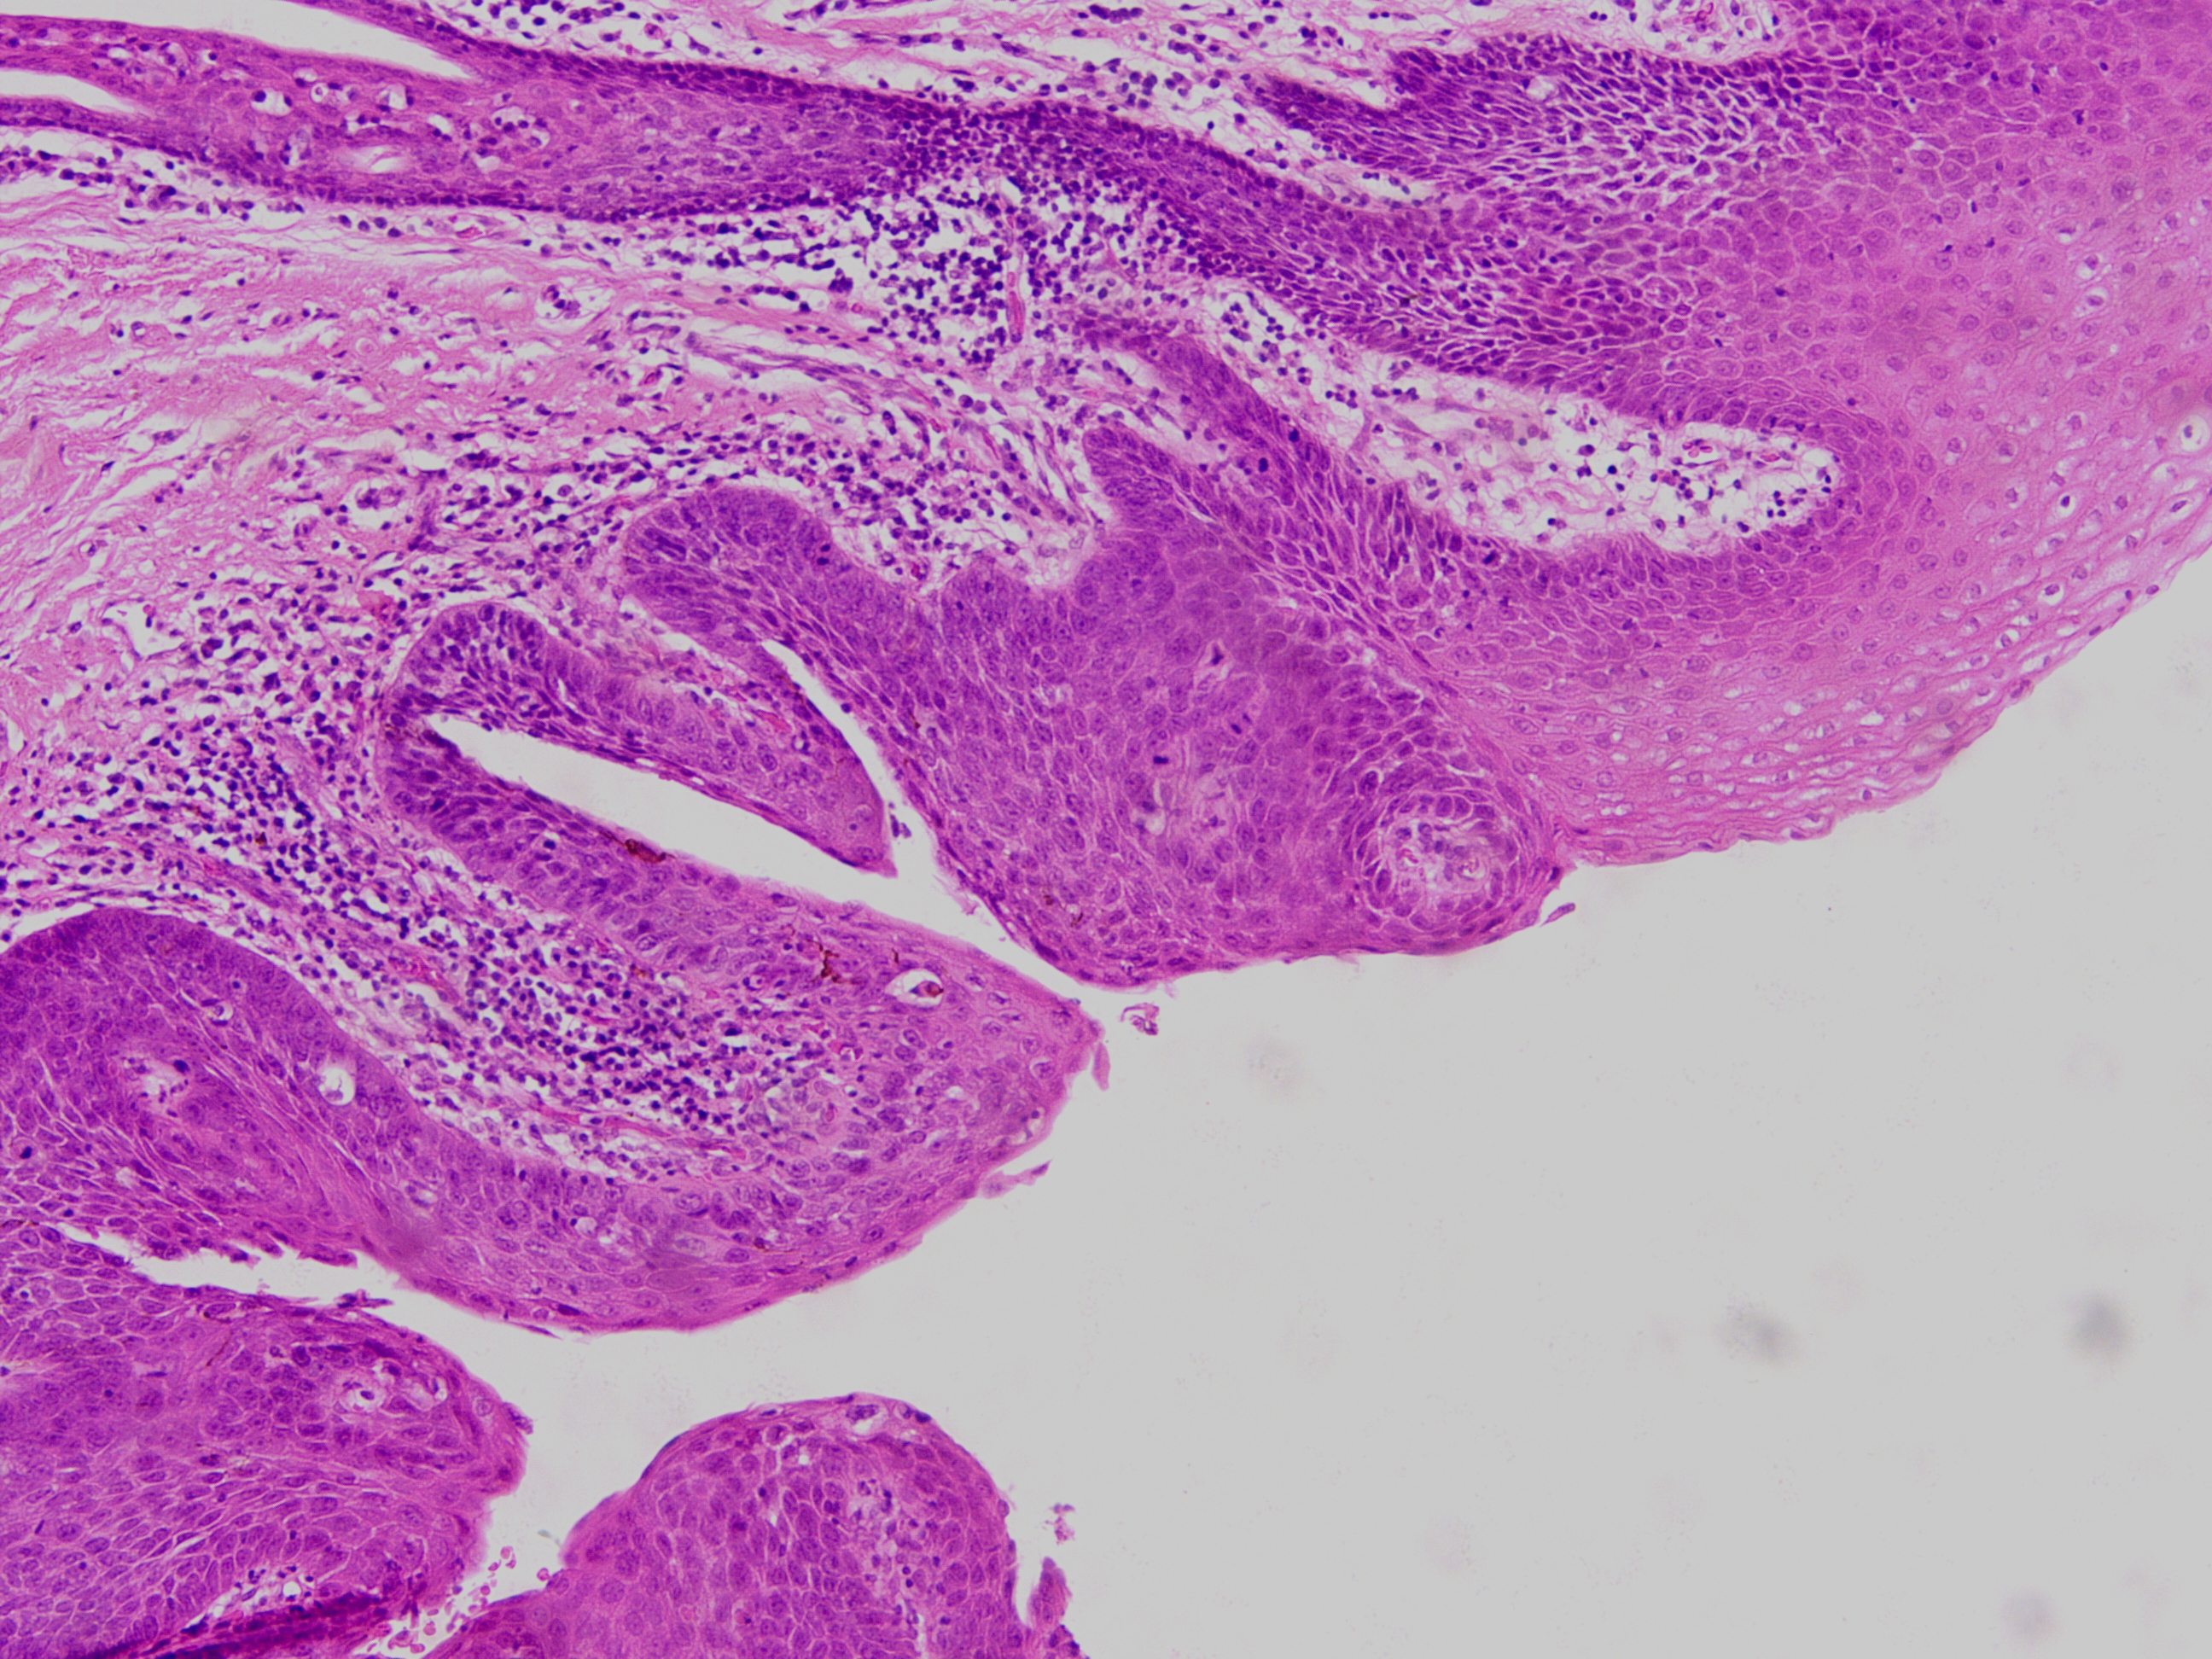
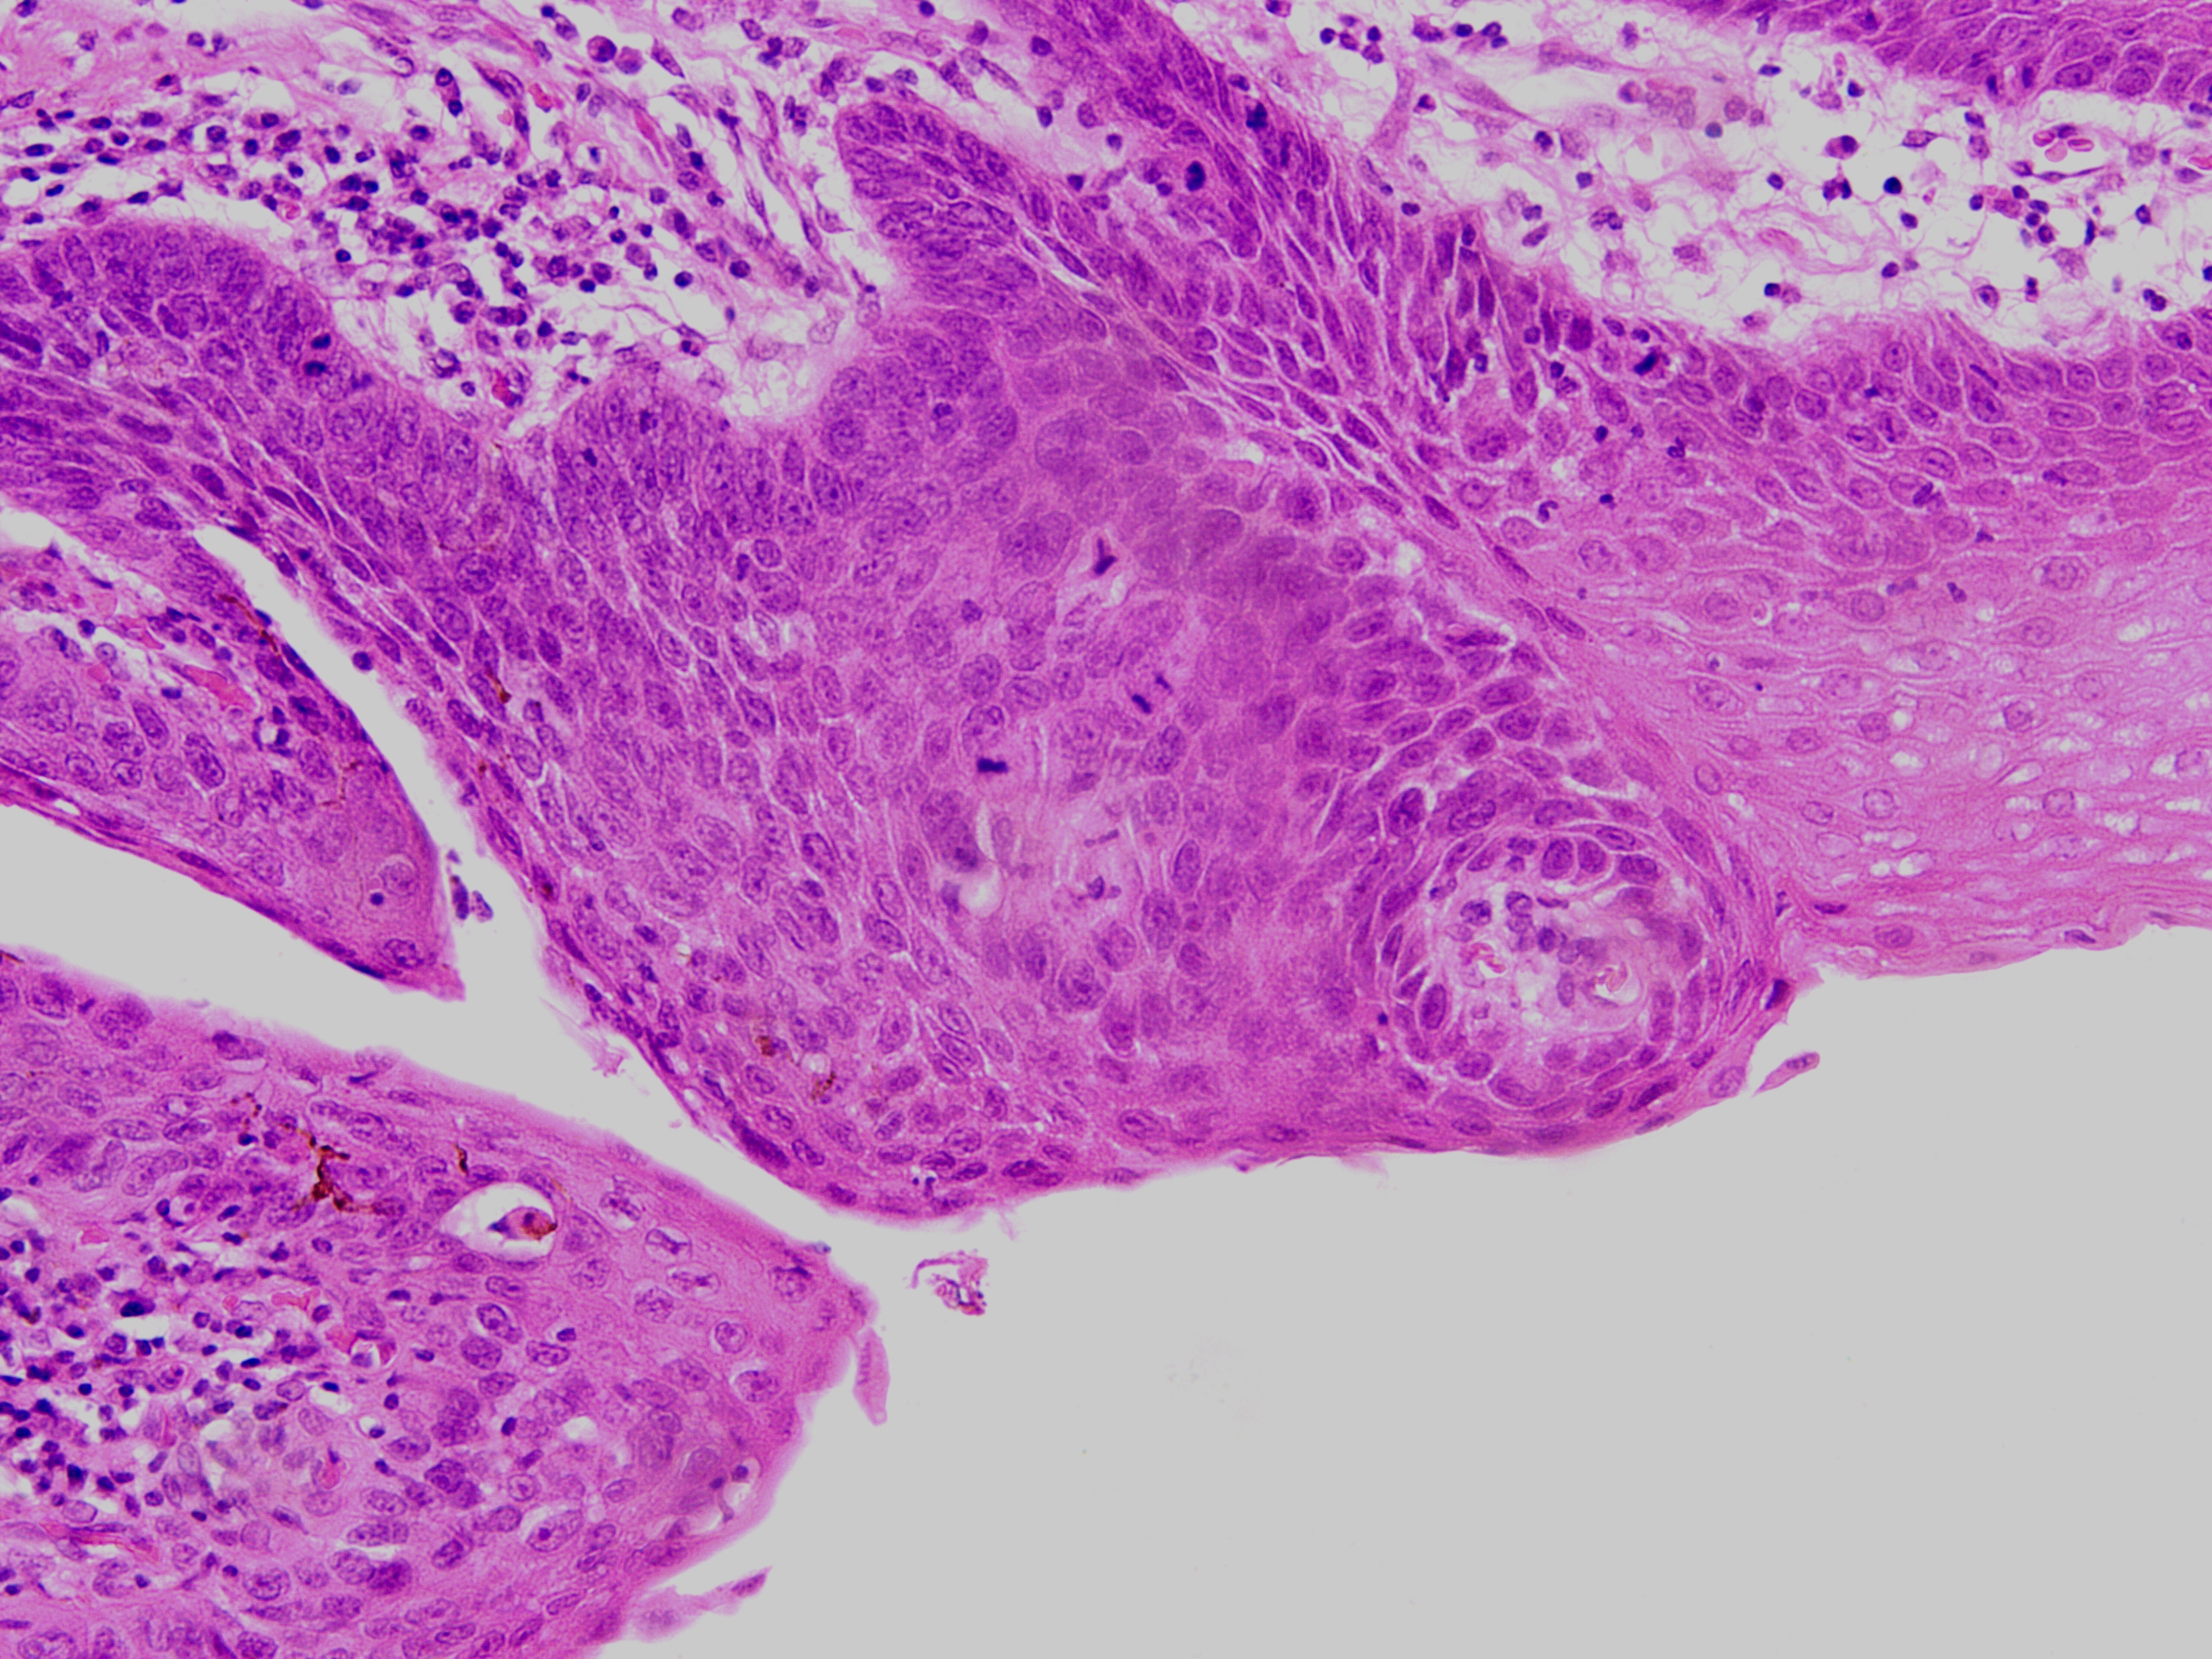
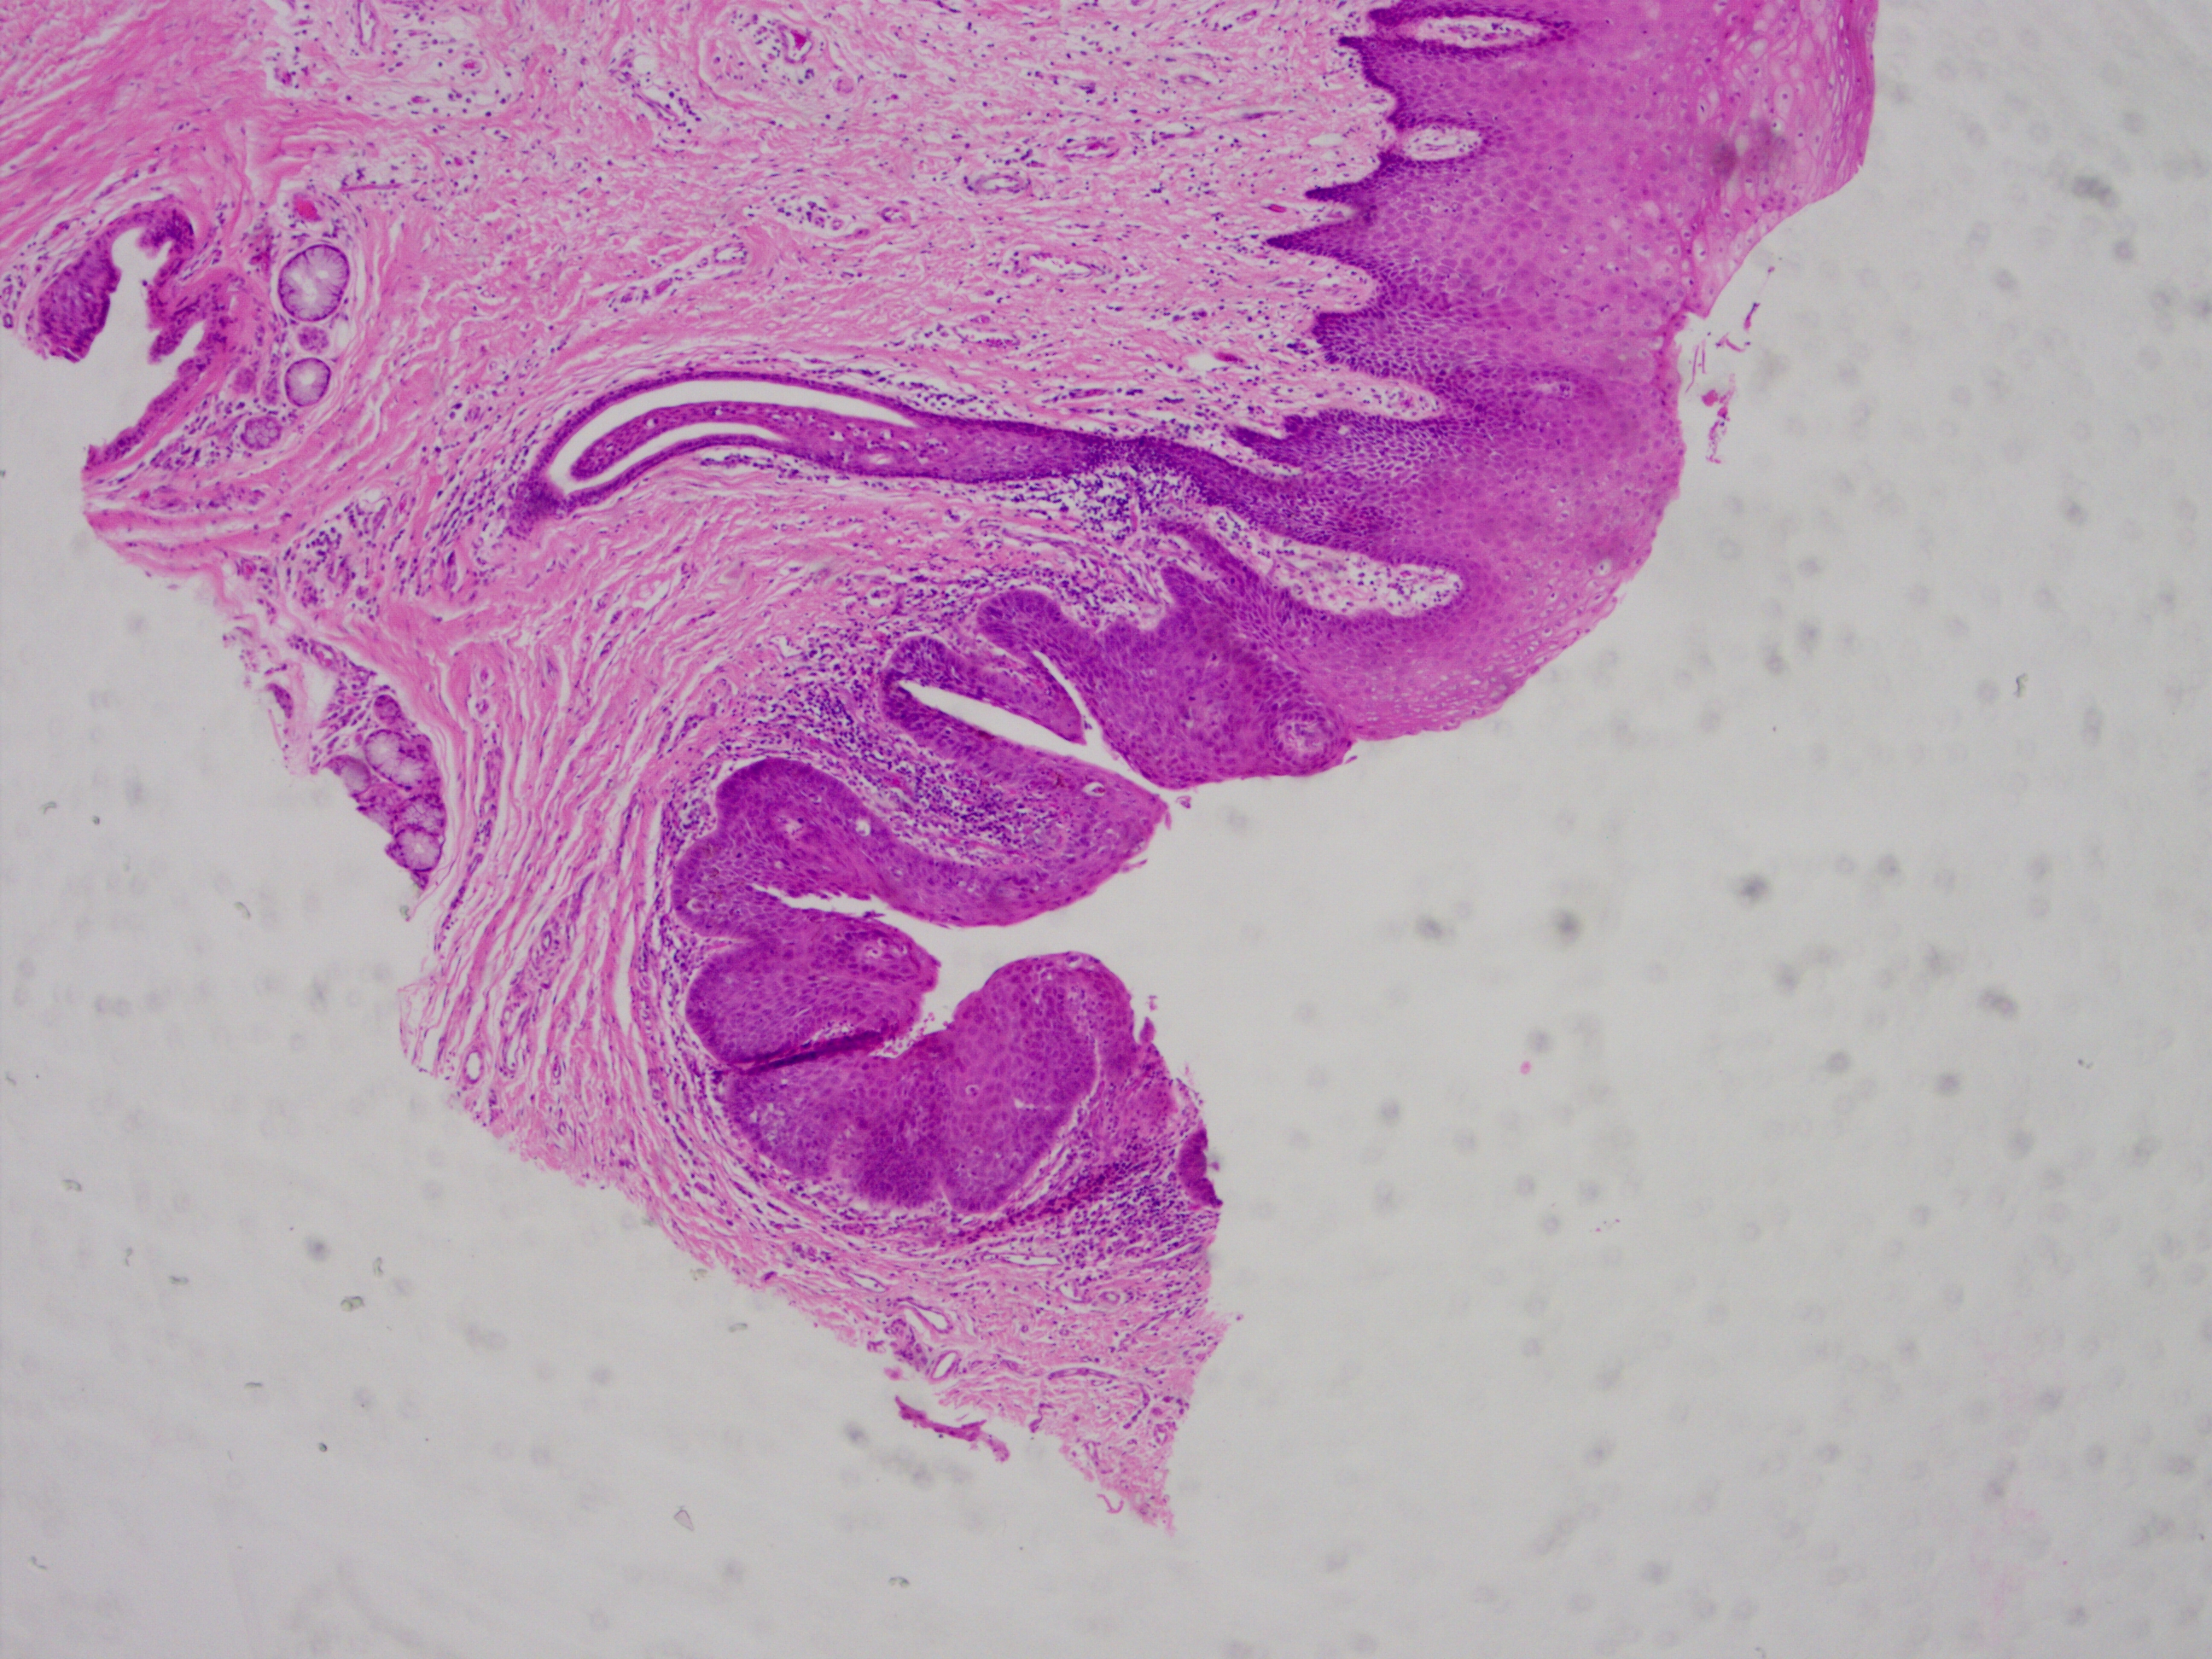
Histology of a lesion of the oropharynx or palate (H&E). The pathologist photographed the lesion using 10x, 20x and 4x objectives, in that order.
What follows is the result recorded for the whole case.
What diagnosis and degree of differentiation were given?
Well differentiated squamous cell carcinoma of the oropharynx or palate.